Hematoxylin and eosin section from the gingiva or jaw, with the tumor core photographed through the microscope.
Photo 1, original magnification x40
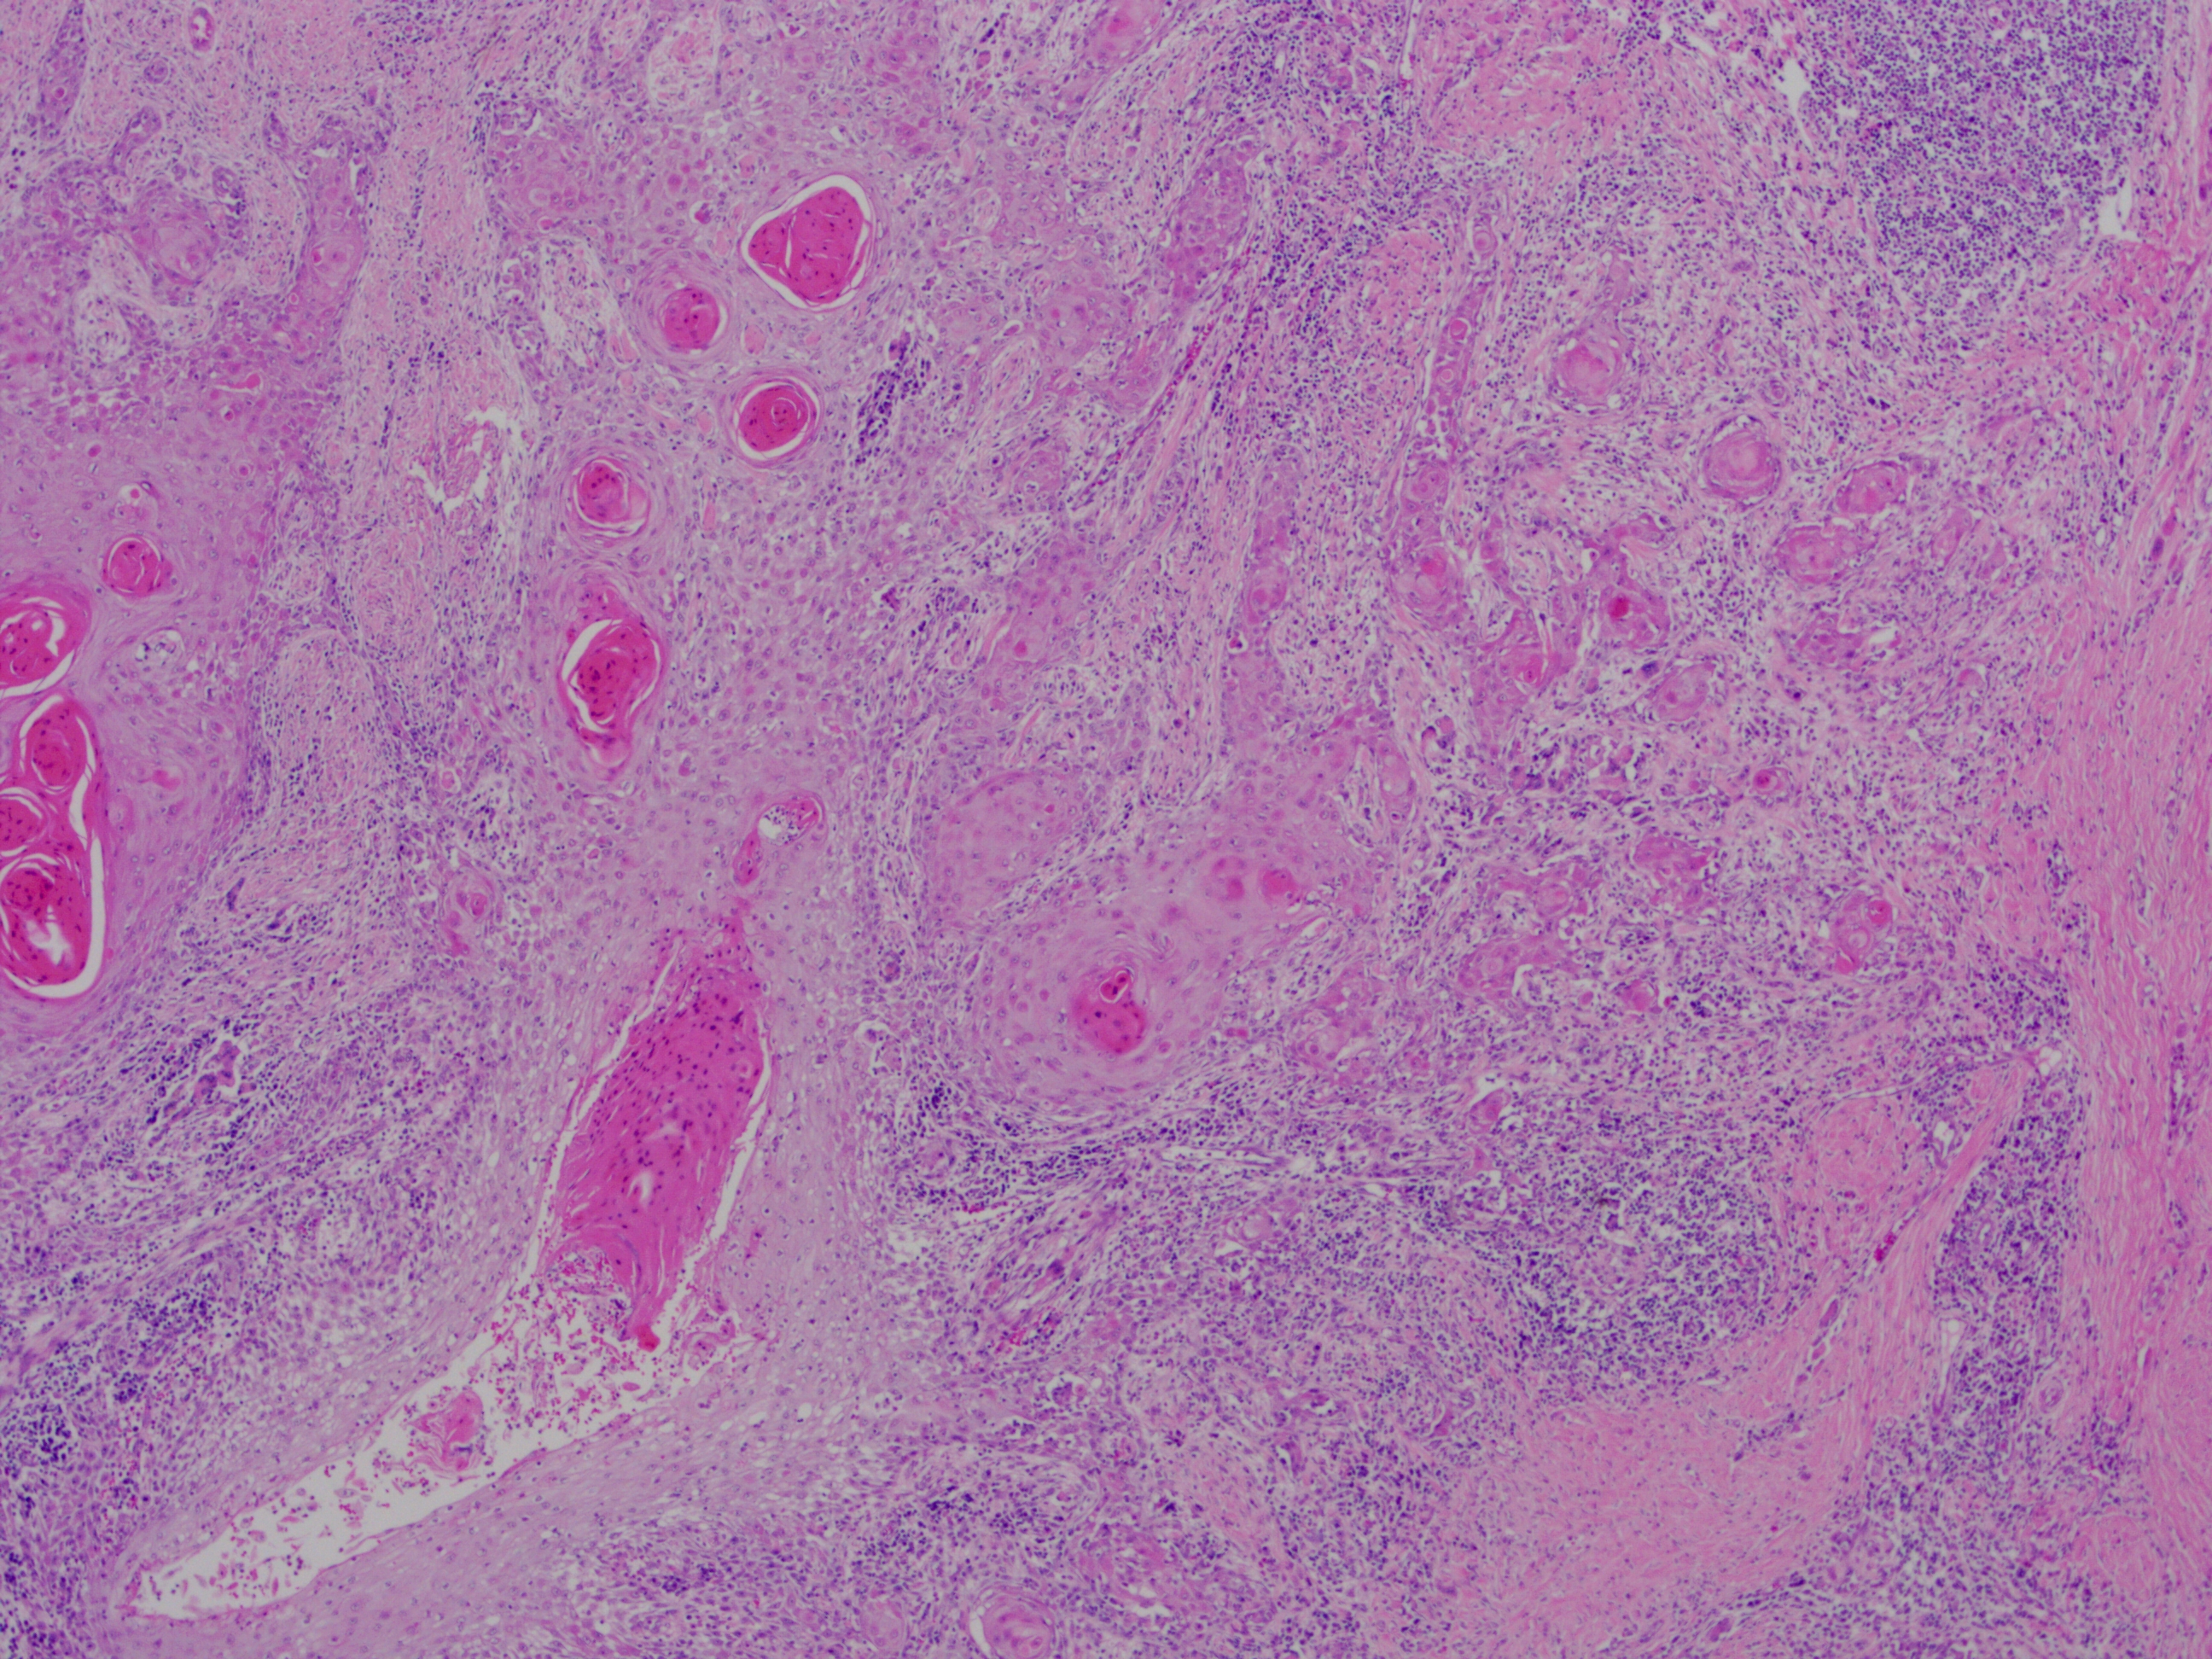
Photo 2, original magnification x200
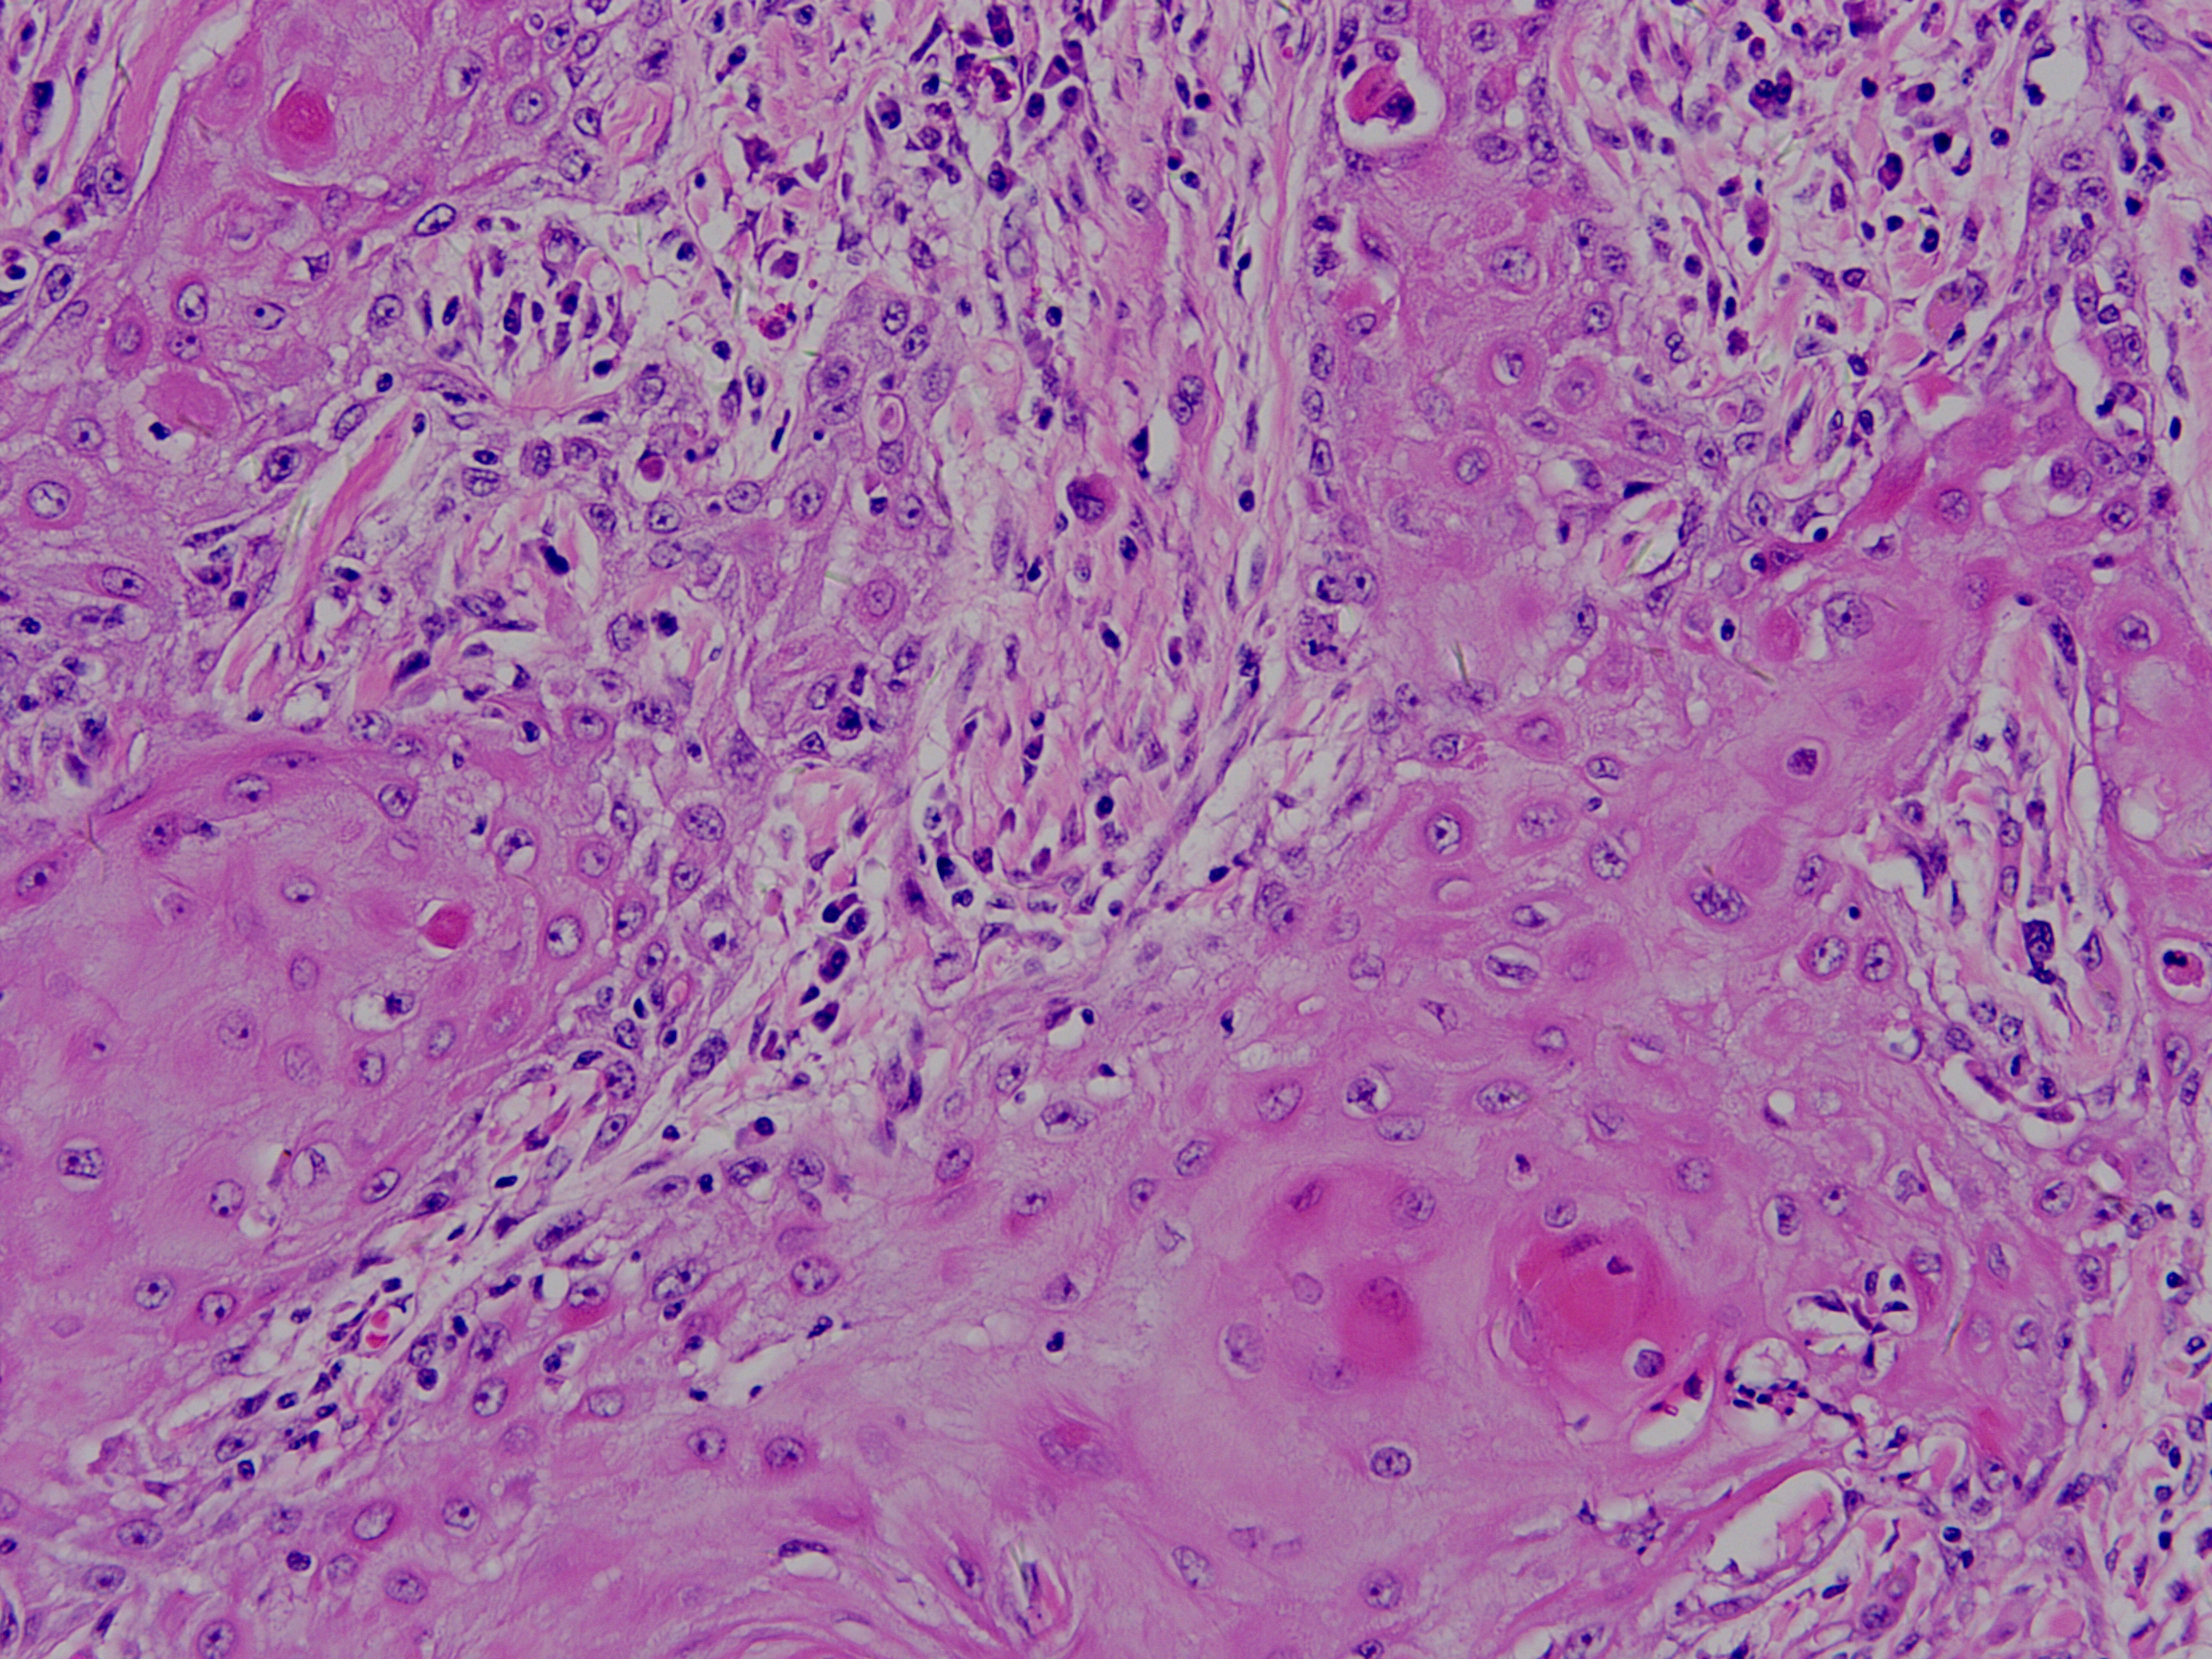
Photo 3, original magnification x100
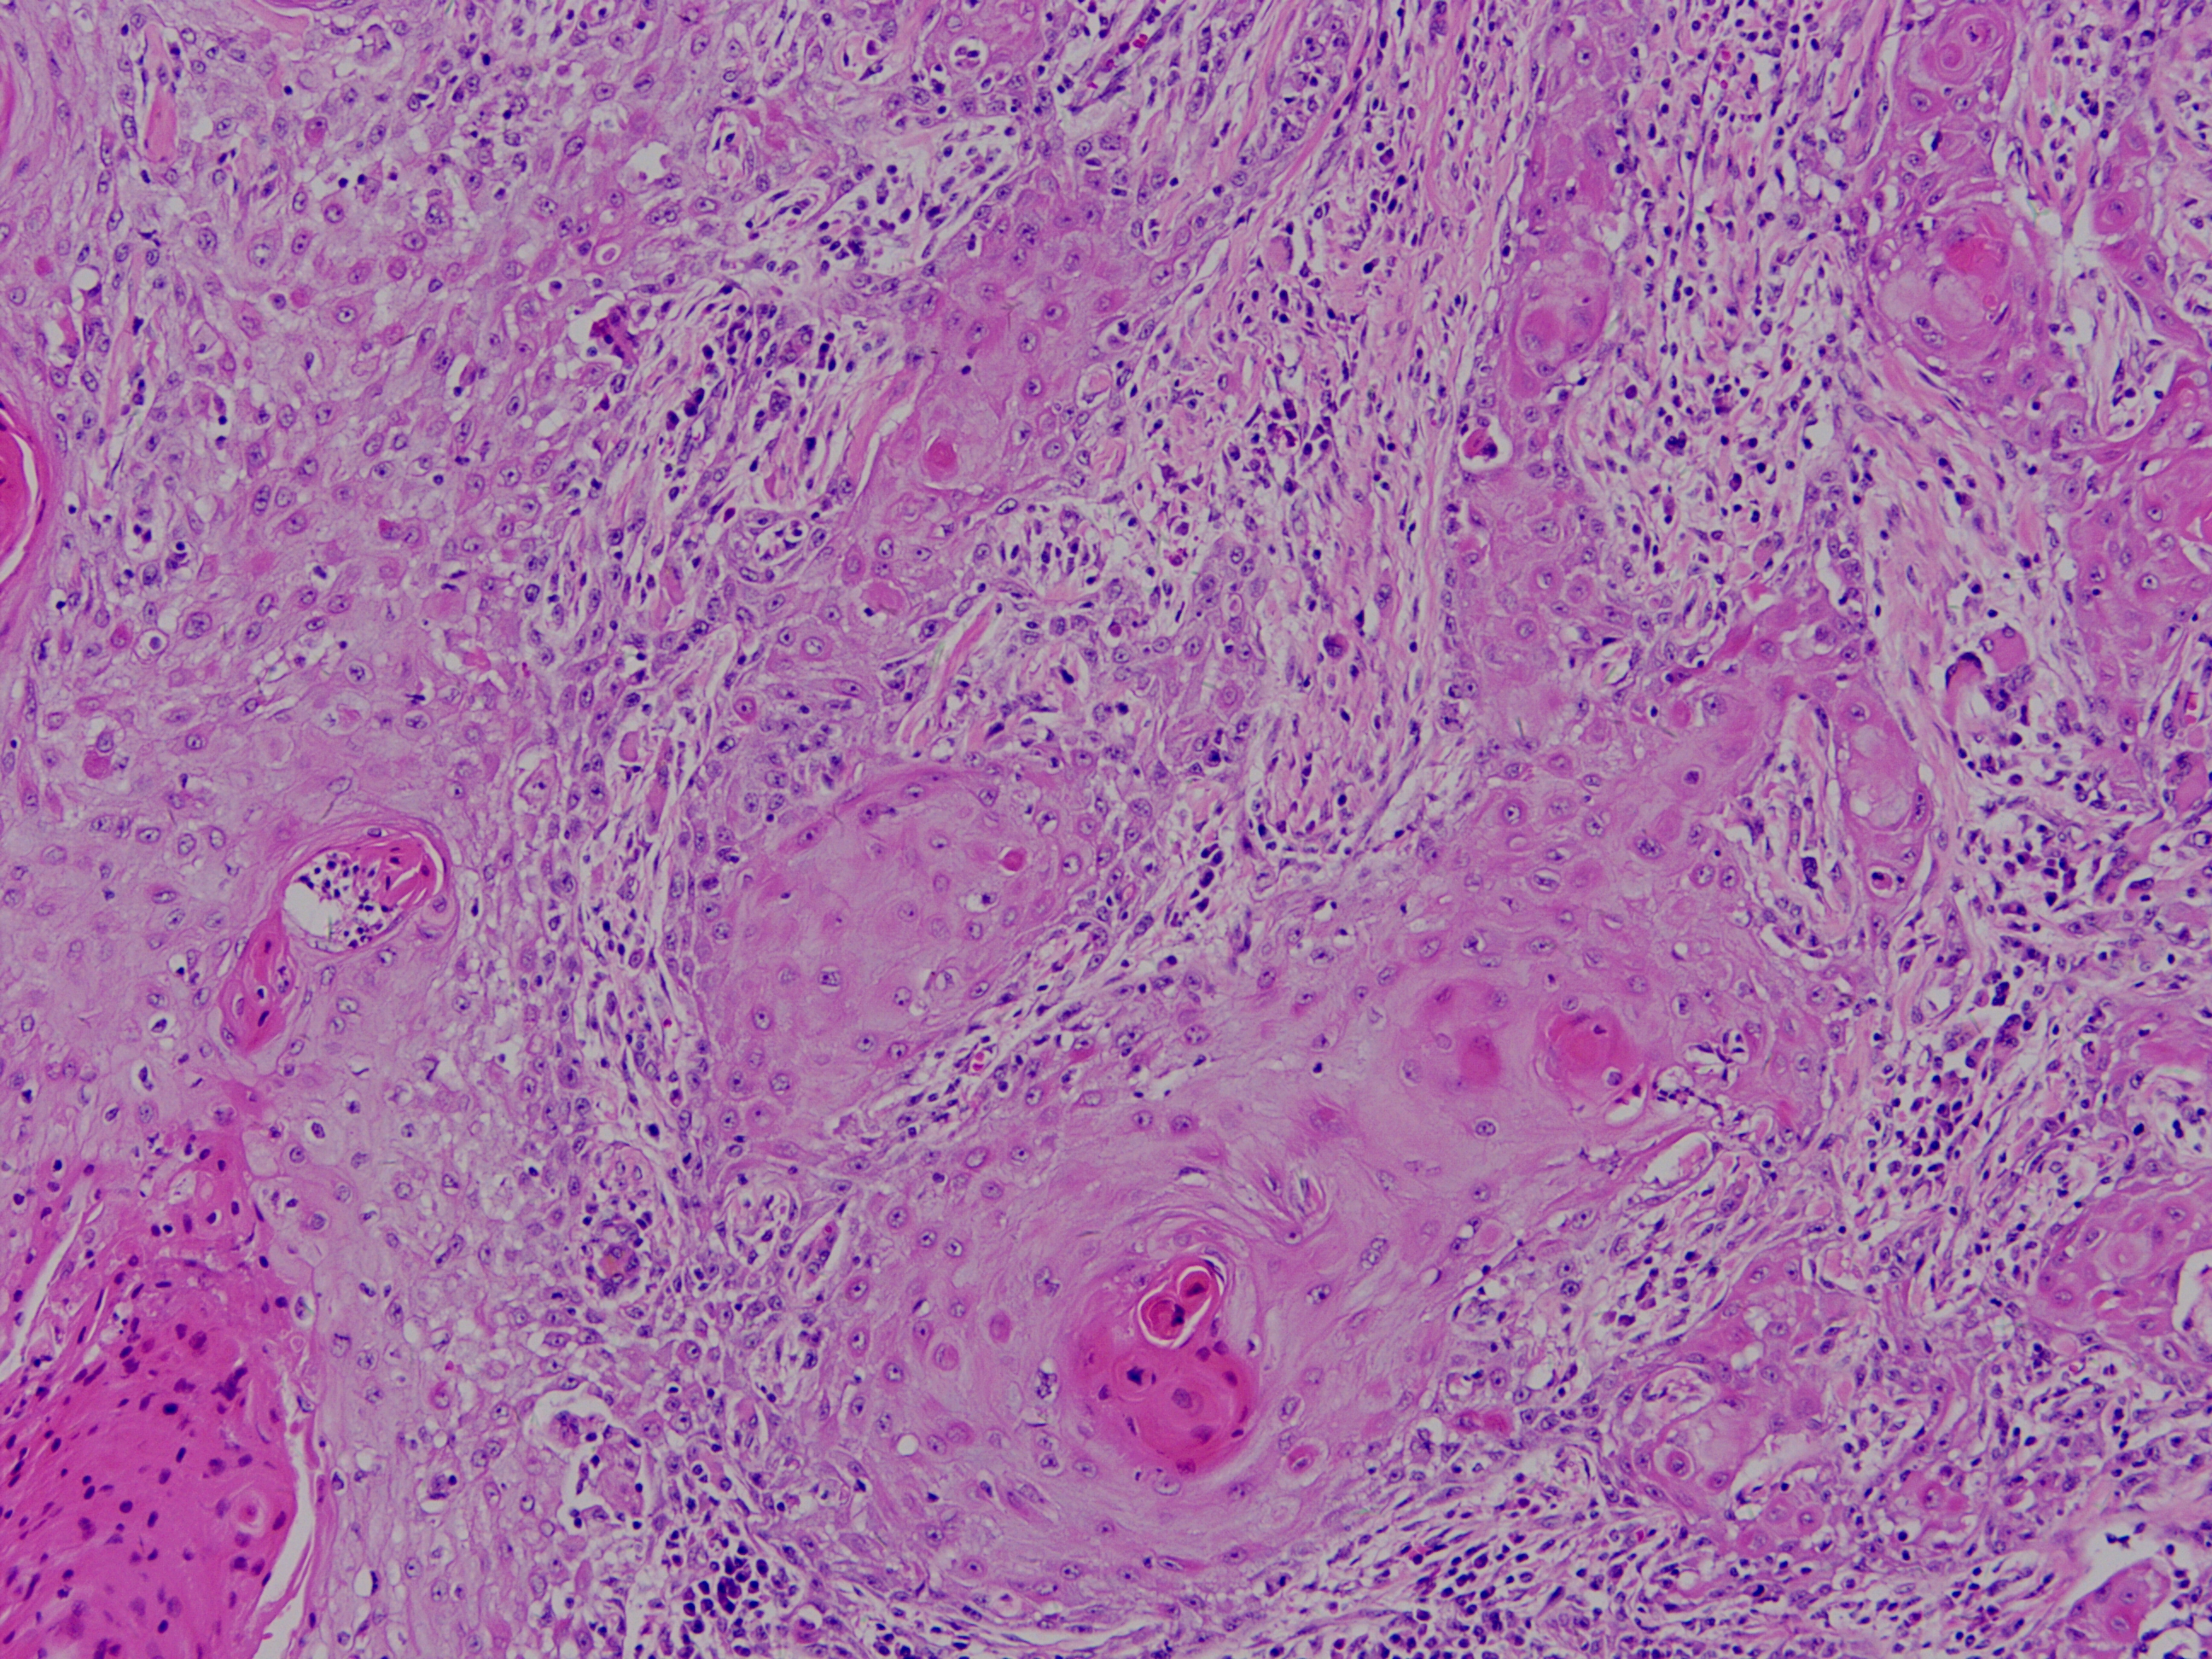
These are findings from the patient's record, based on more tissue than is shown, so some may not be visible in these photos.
The recorded diagnosis is moderately differentiated squamous cell carcinoma of the gingiva or jaw. The record also documents lymph node metastasis. The record does not list vascular invasion or perineural invasion. The surgical margin was recorded as negative.